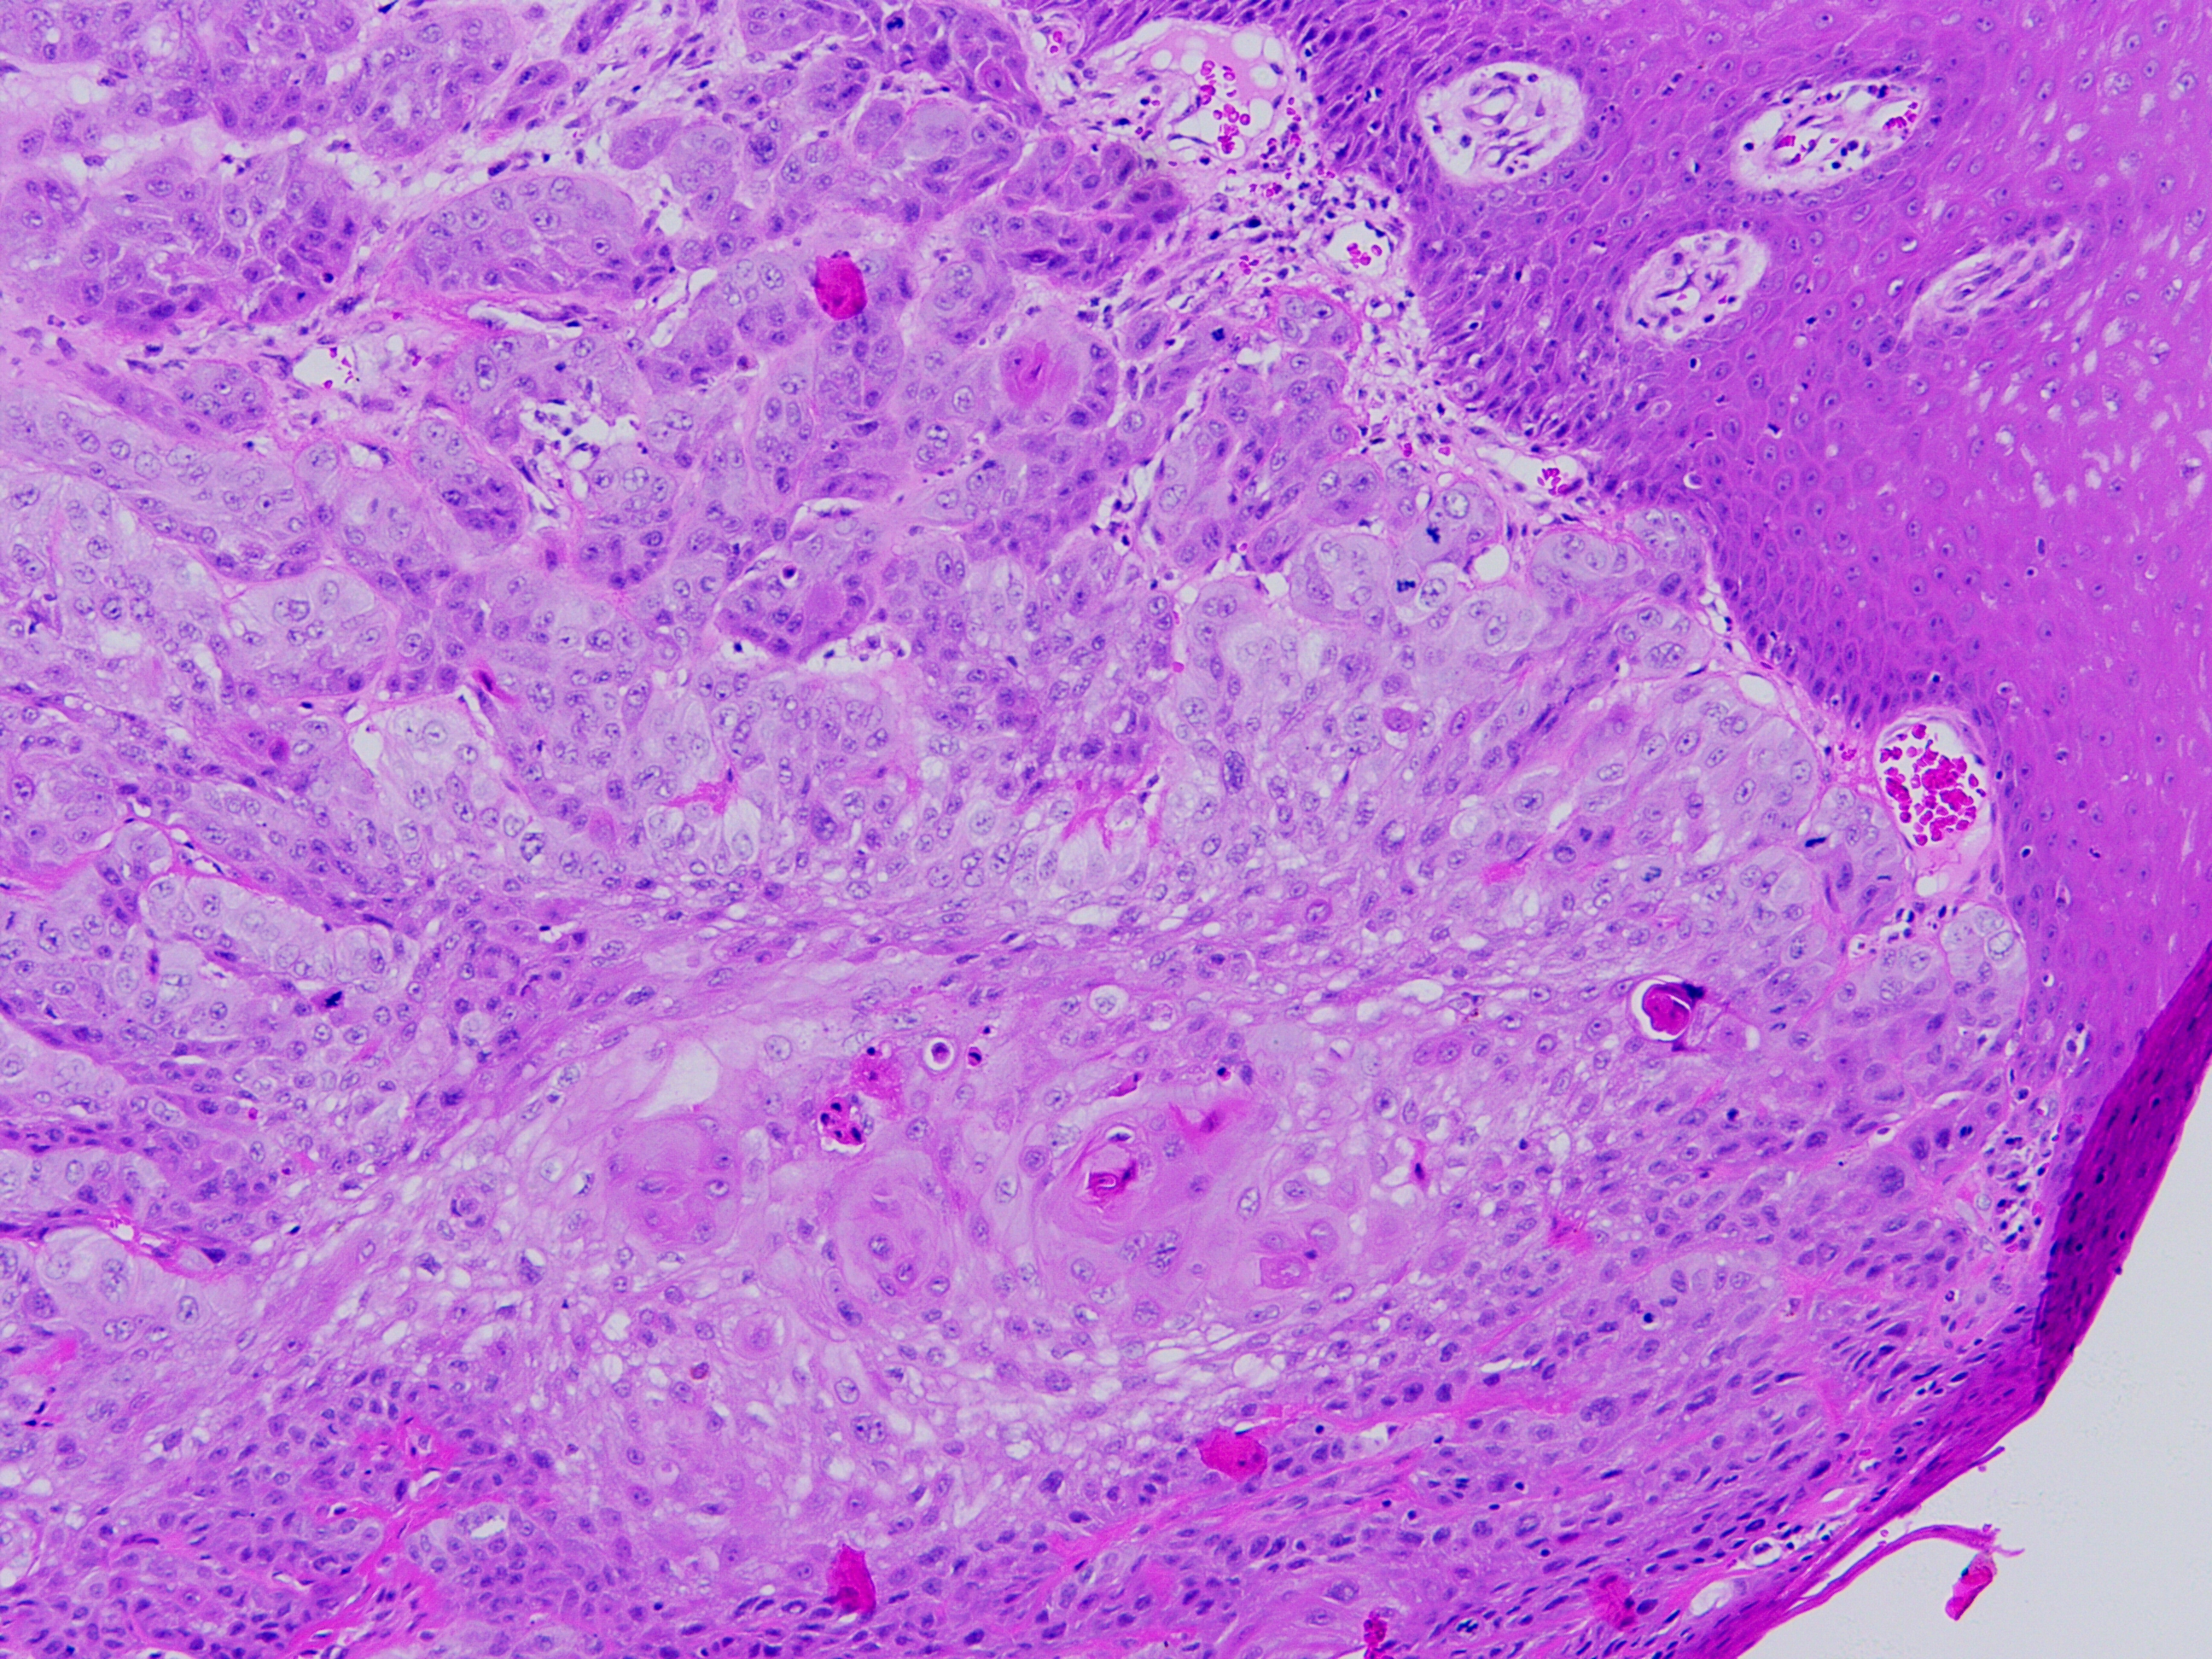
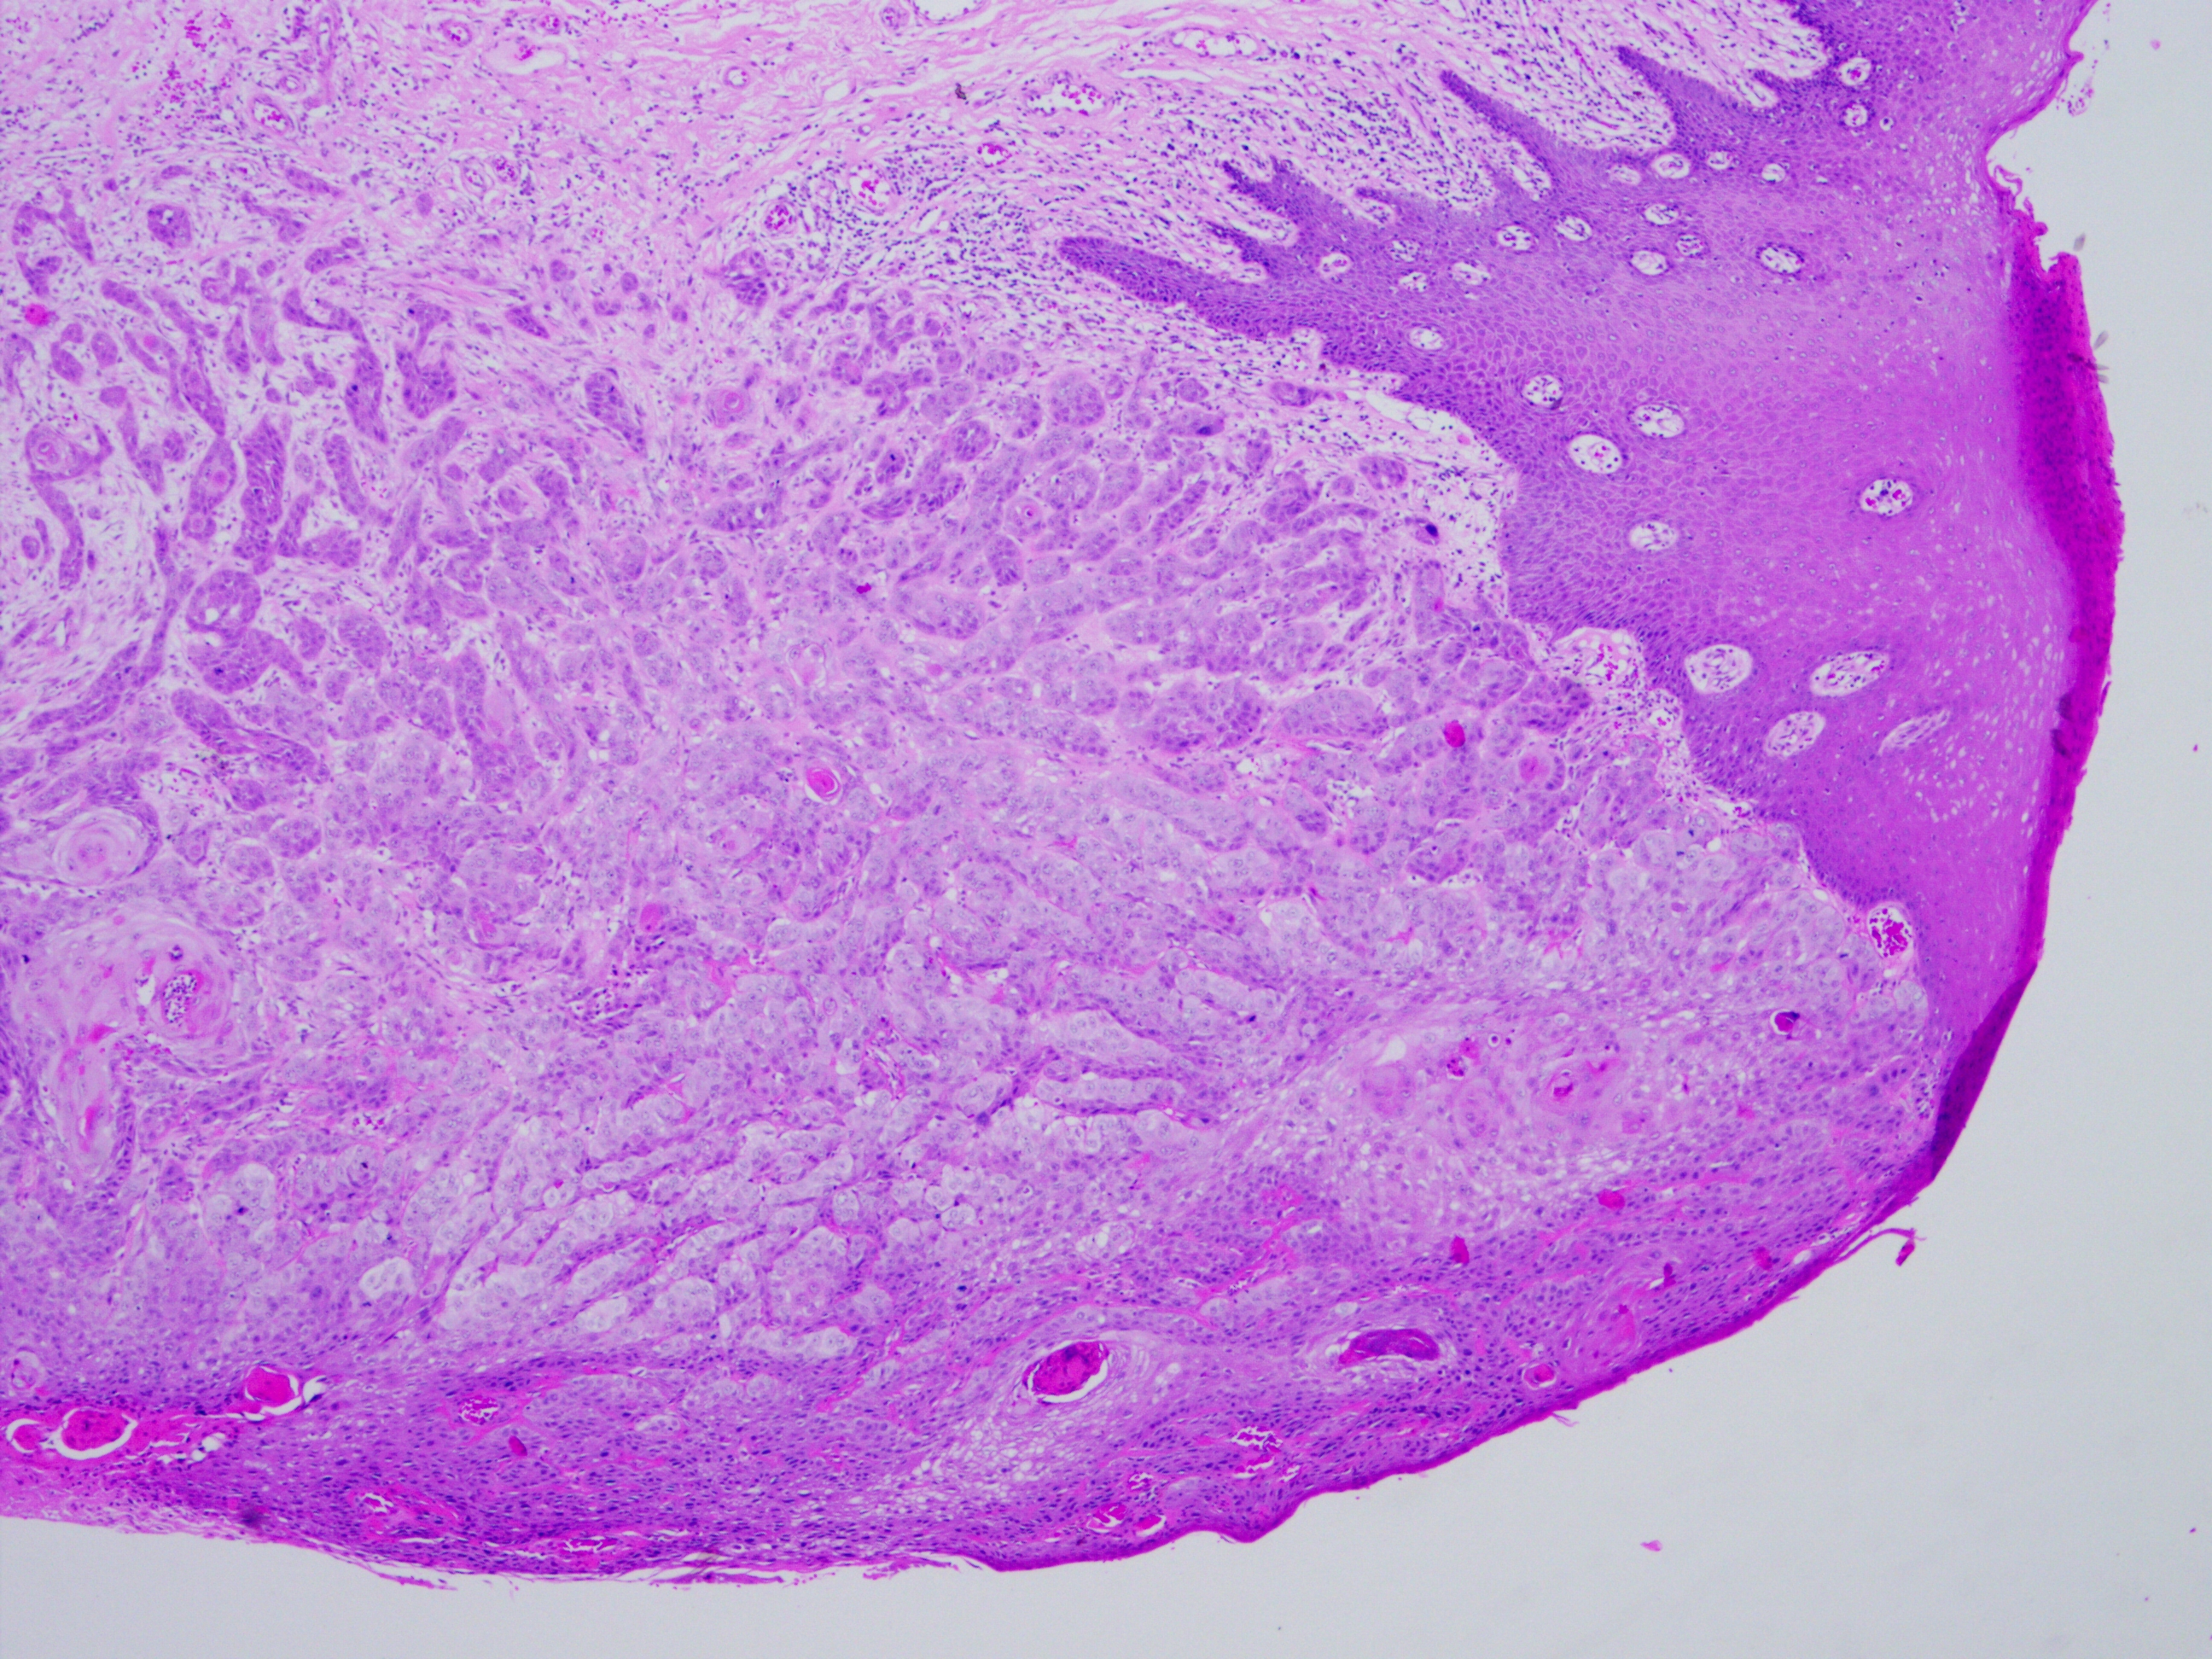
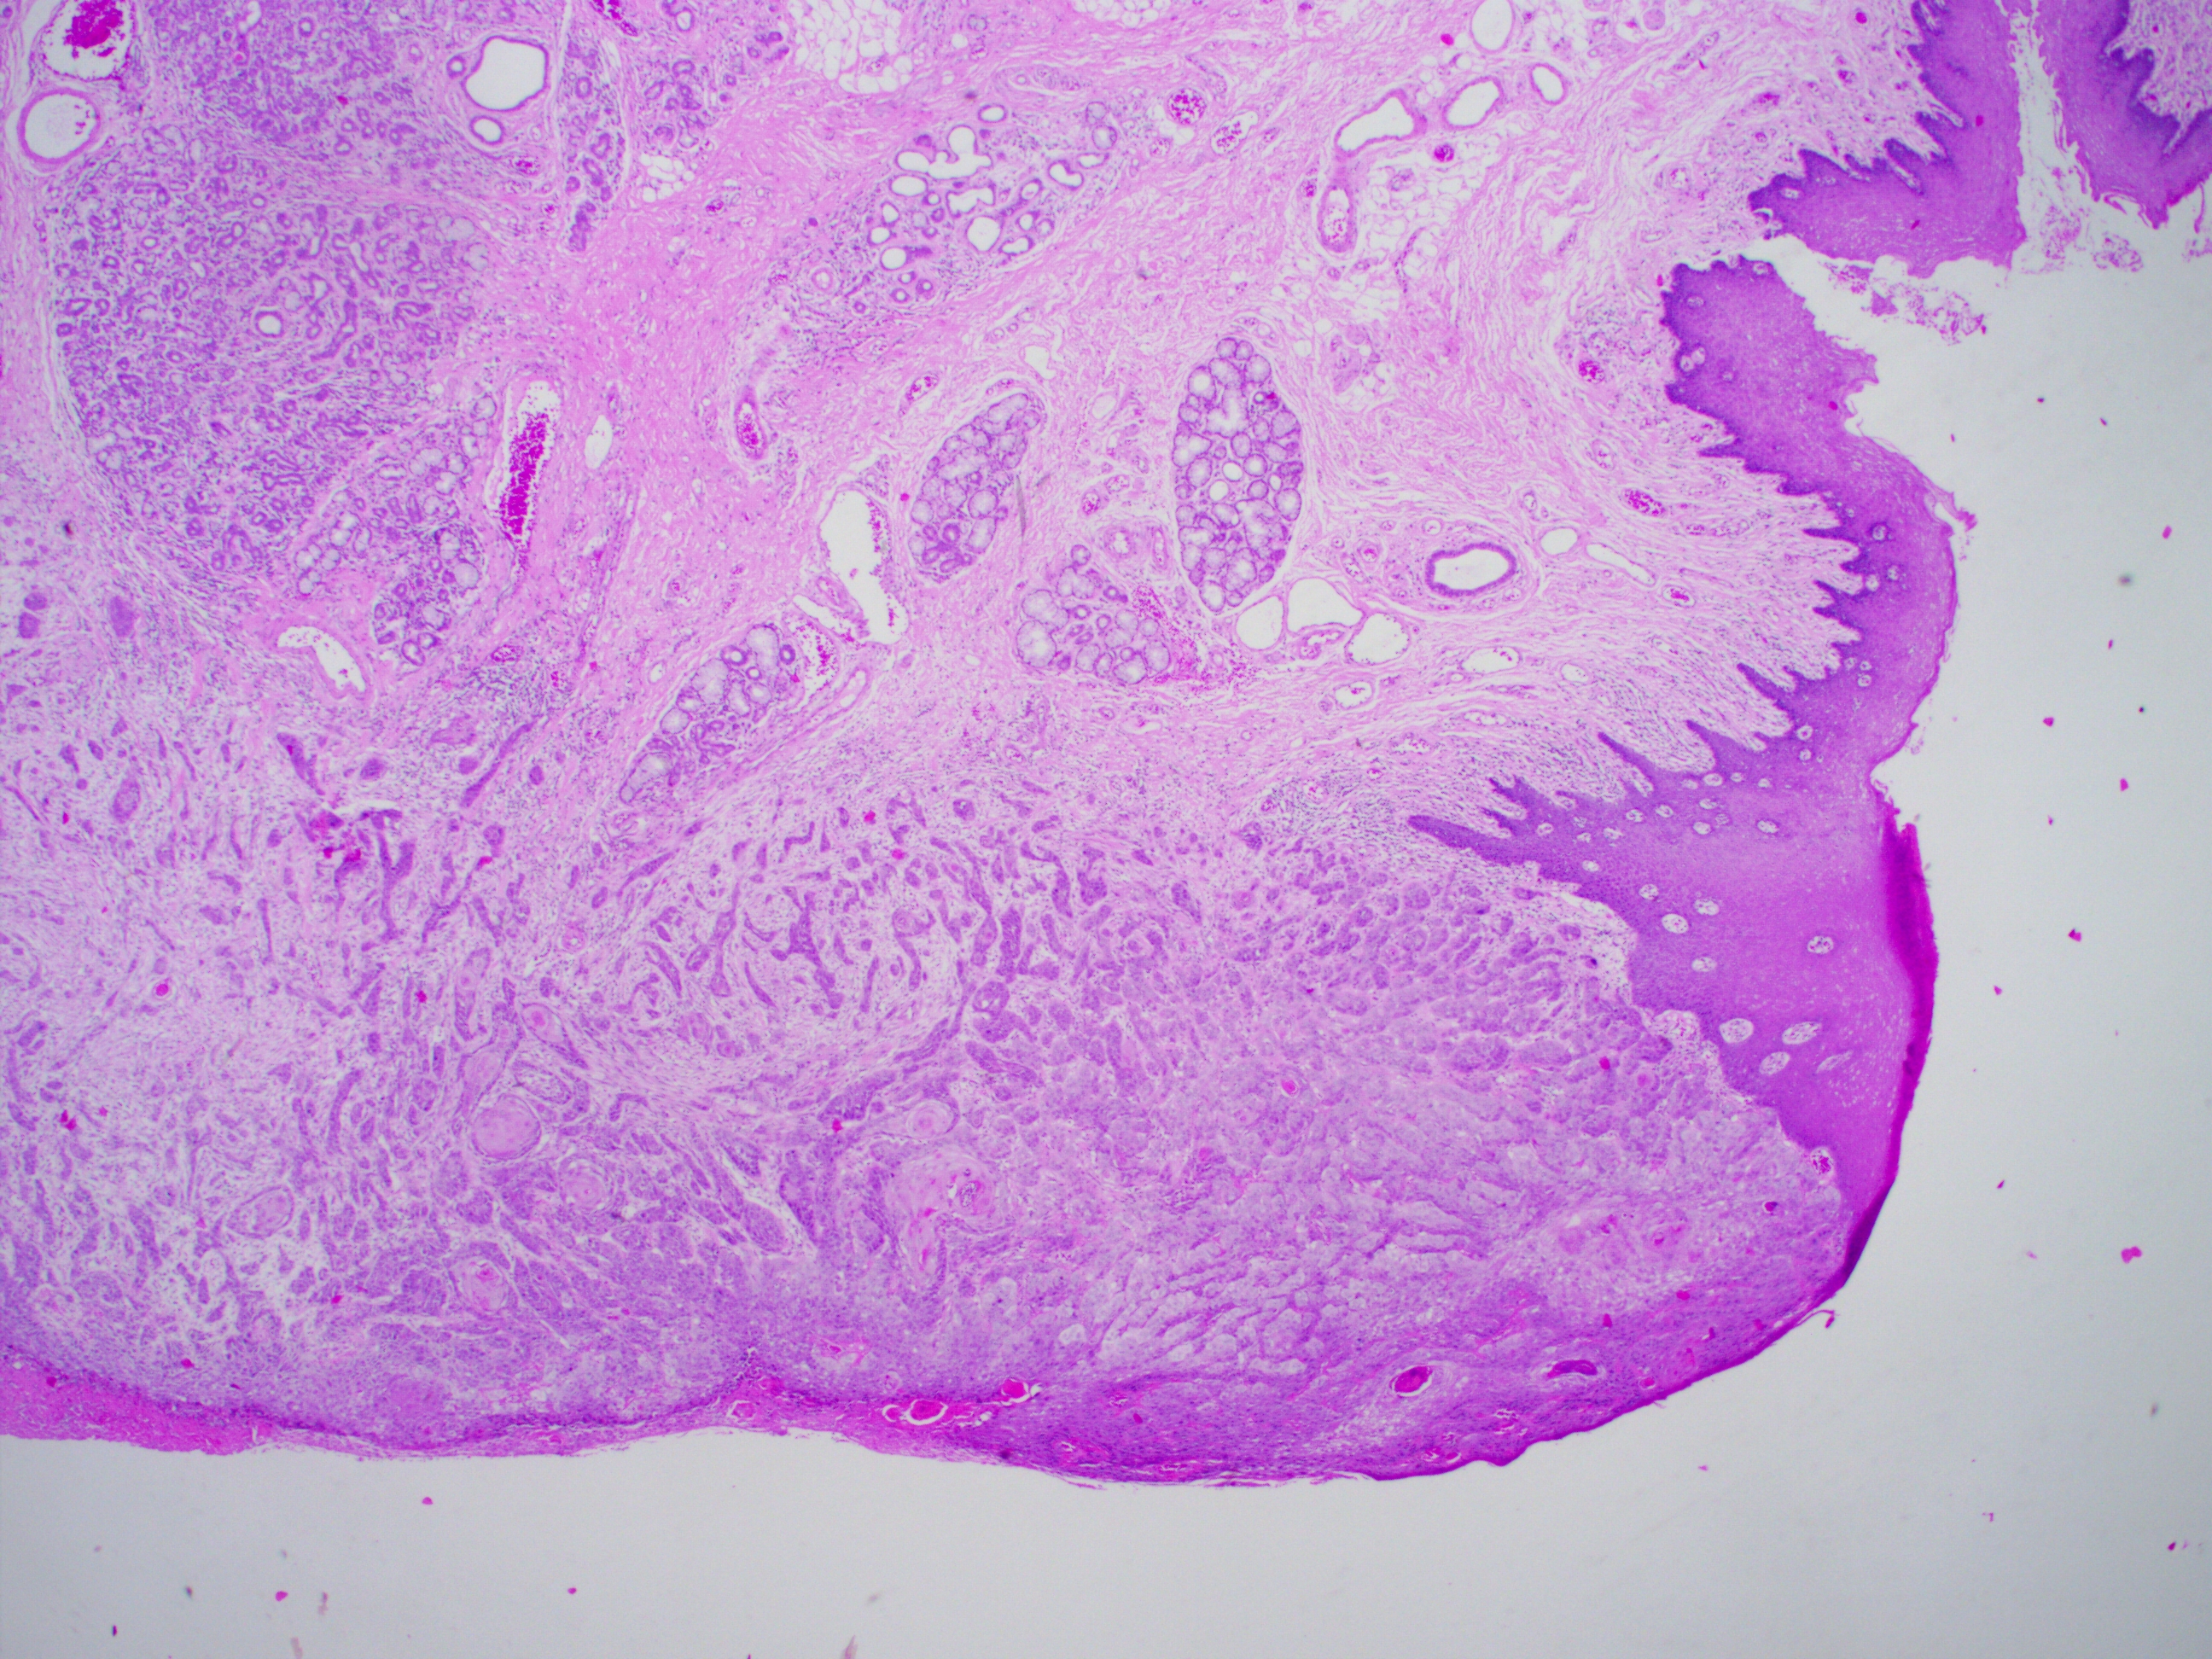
H&E section from the tongue showing the lesion at ×100, ×40 and ×20, in that order.
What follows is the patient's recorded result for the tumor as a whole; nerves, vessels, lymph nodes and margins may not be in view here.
{"diagnosis": "oral squamous cell carcinoma", "differentiation": "moderately differentiated", "recorded_in_chart": {"vascular_invasion": false, "perineural_invasion": false, "surgical_margin": "clear of tumor"}}